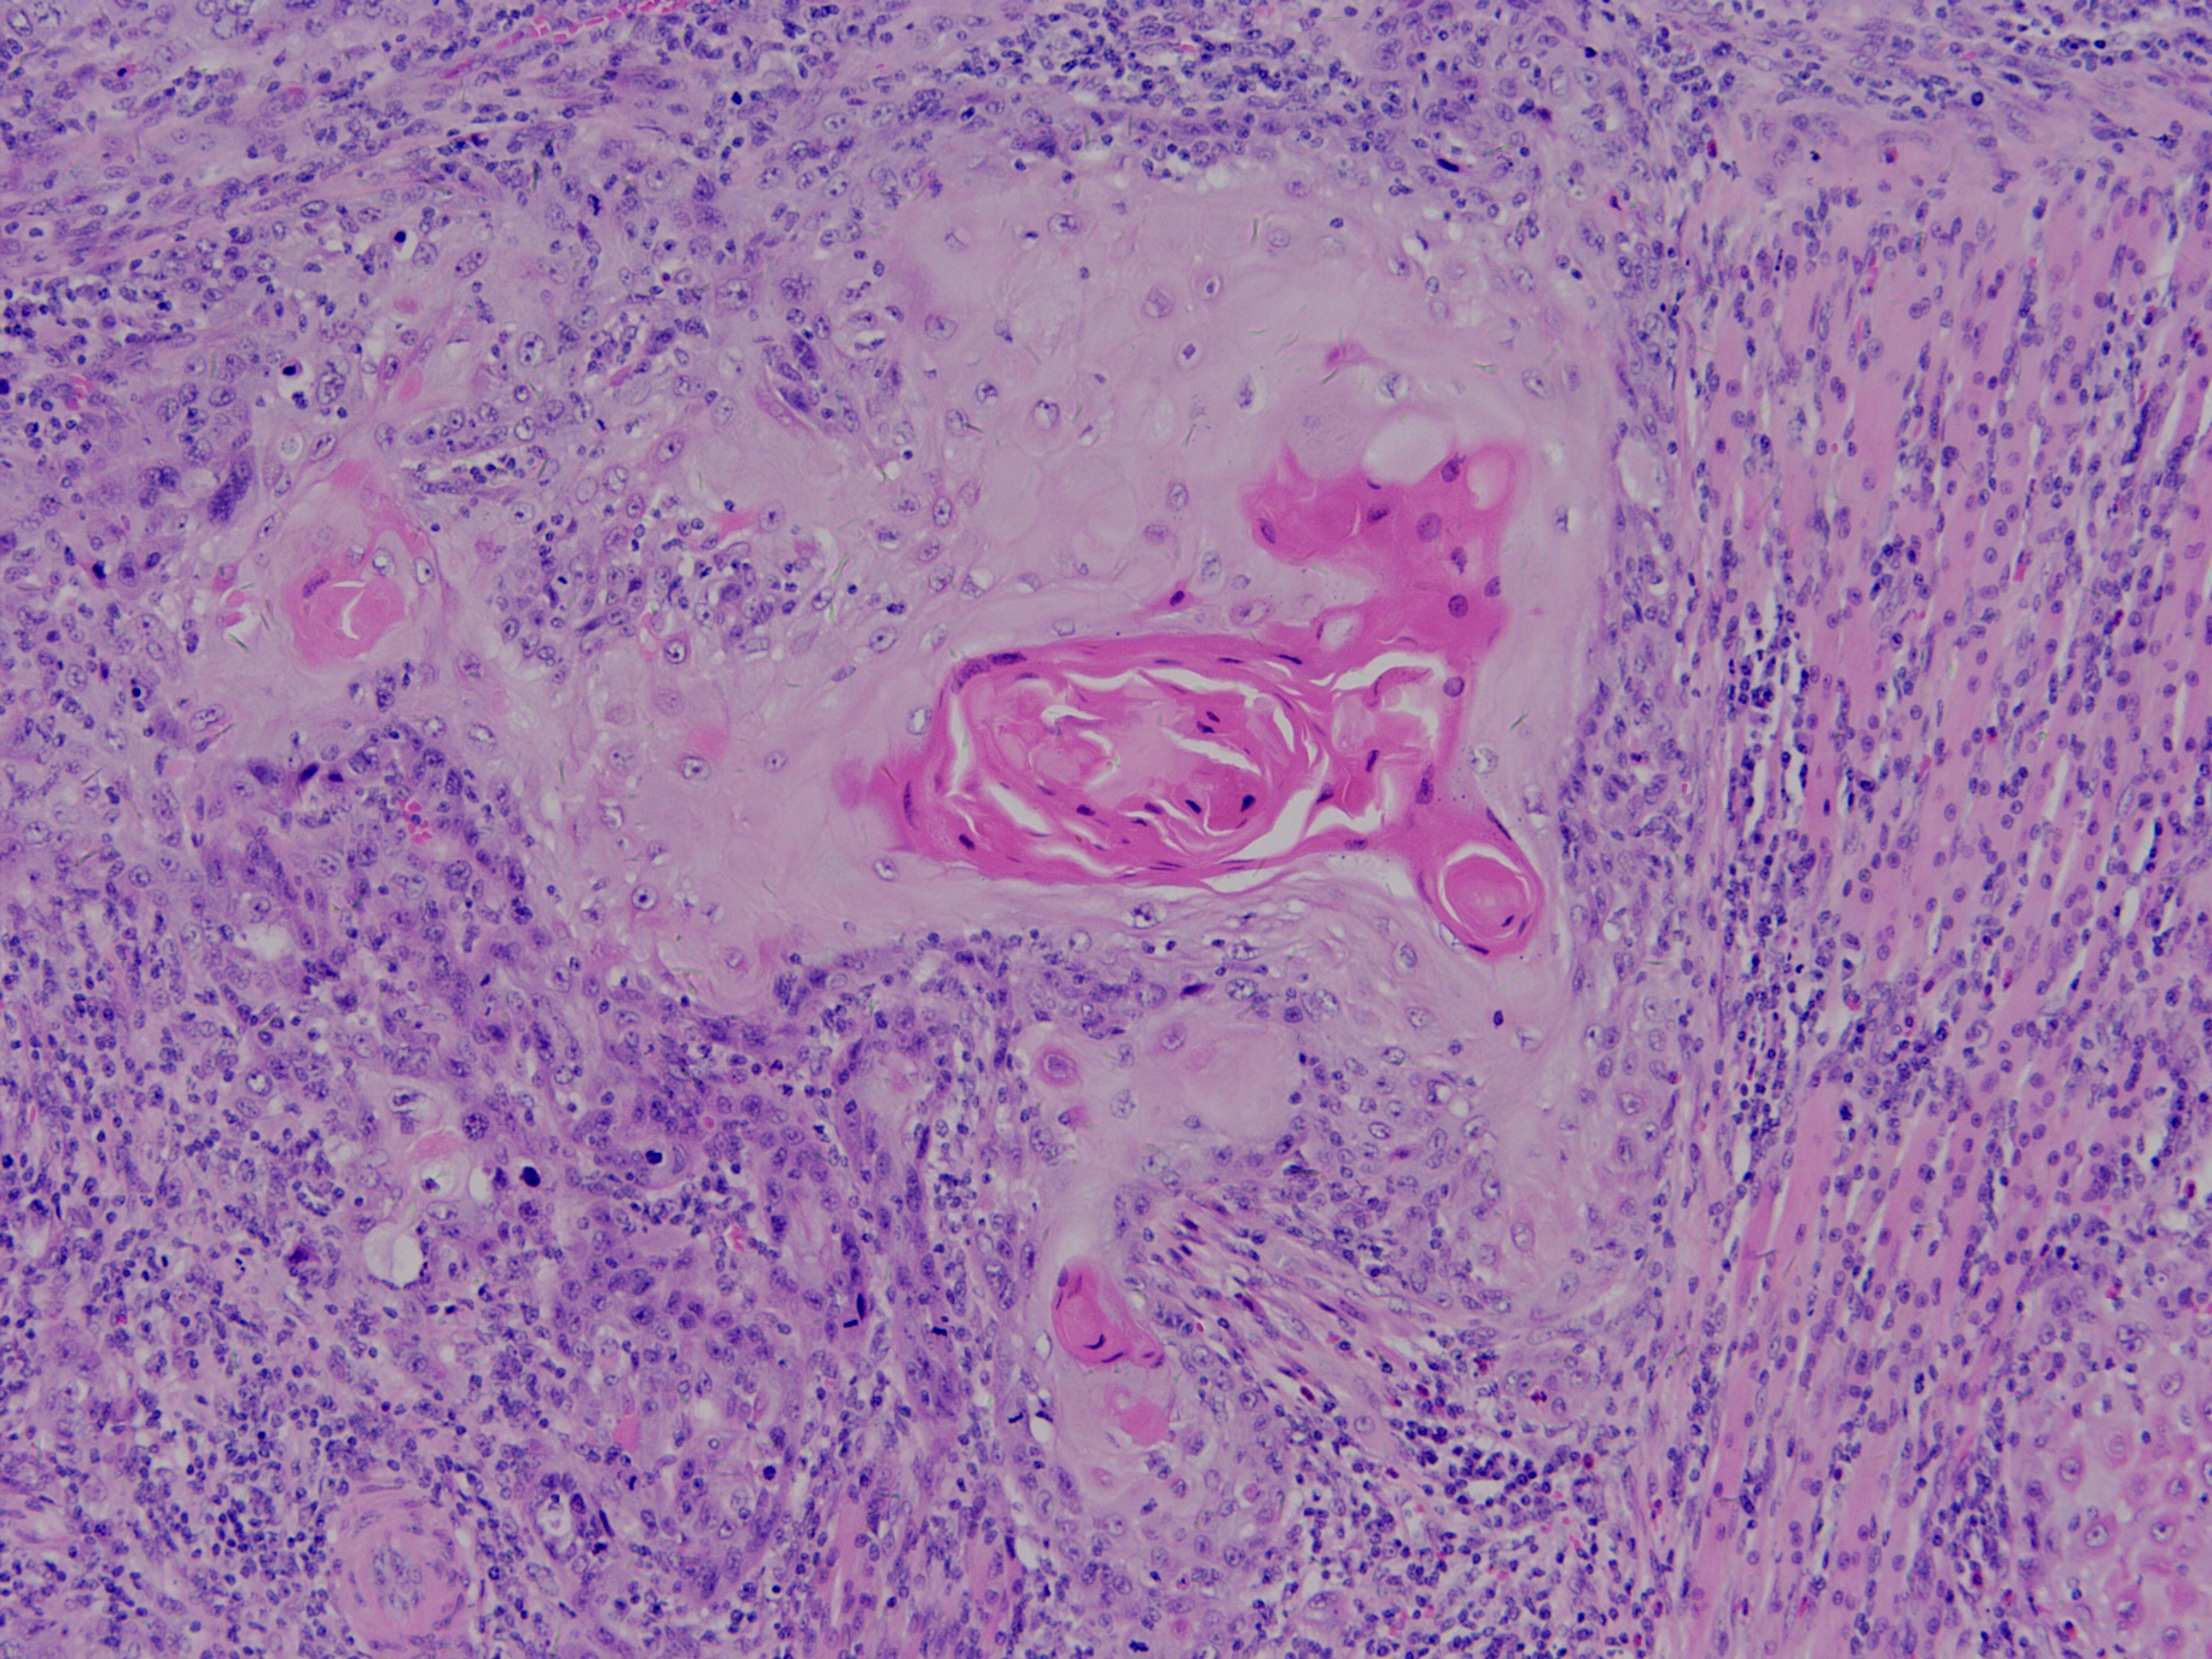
View 1: total magnification 100×.
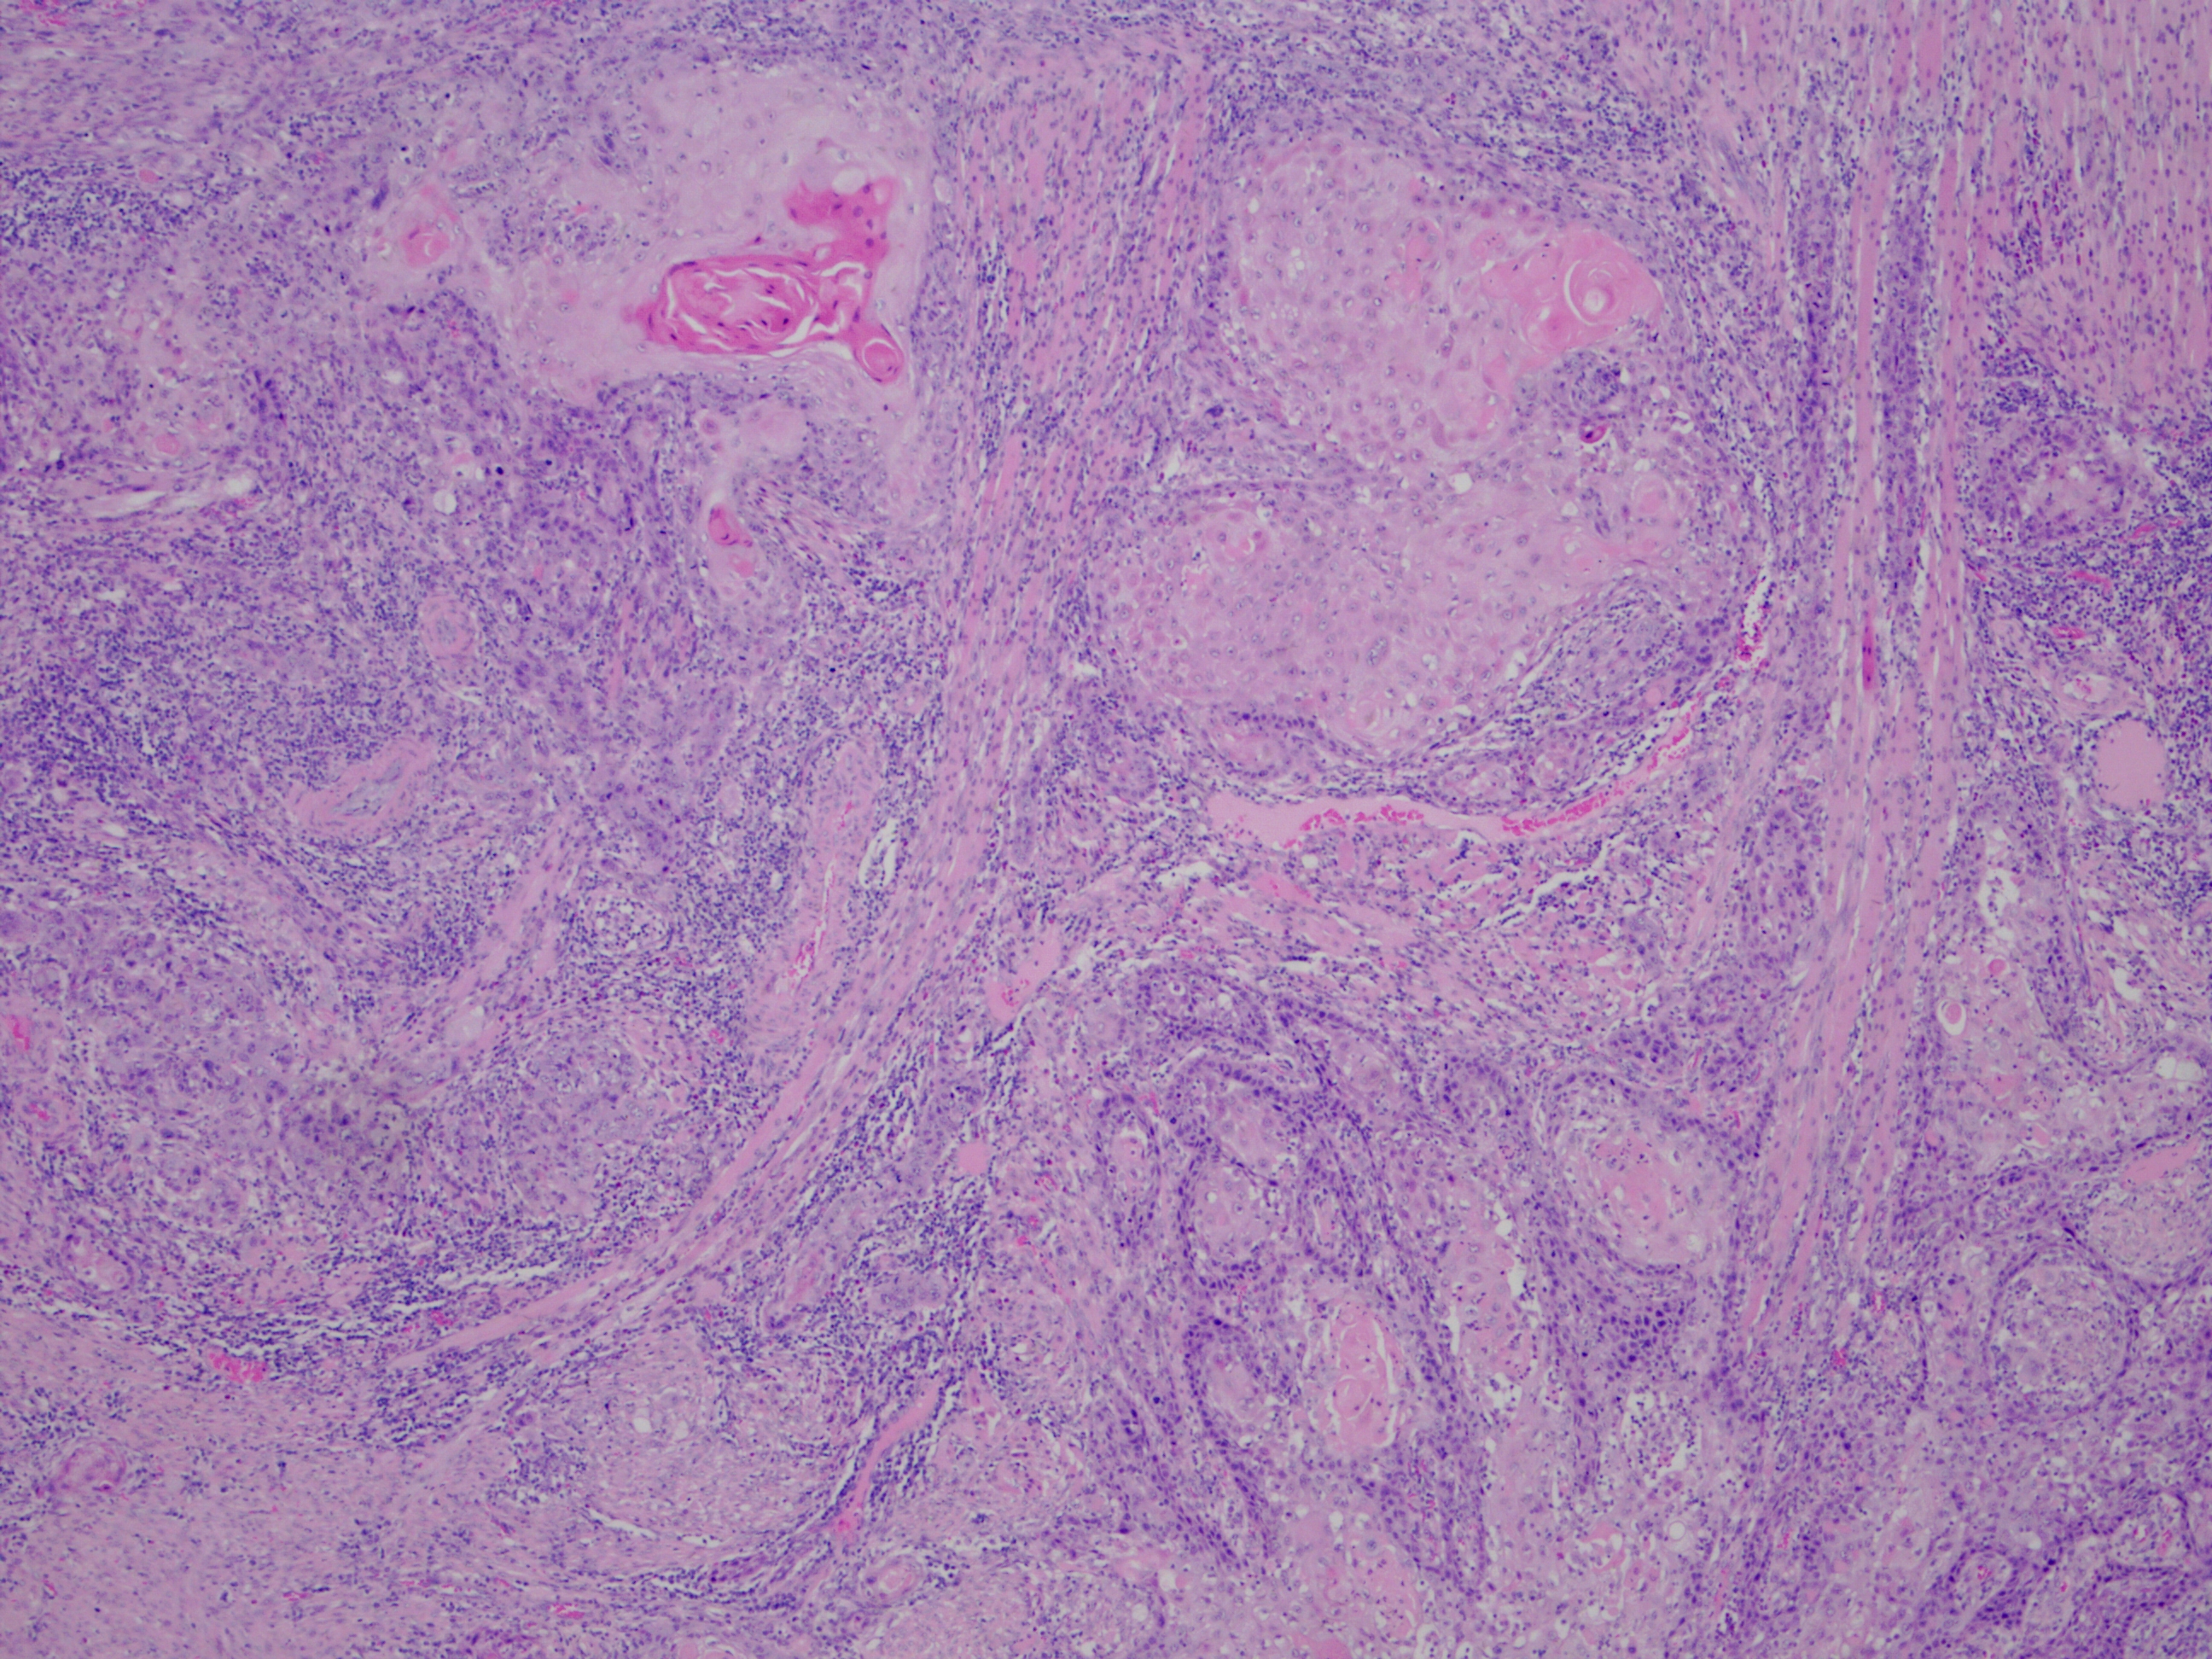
View 2: total magnification 40×.
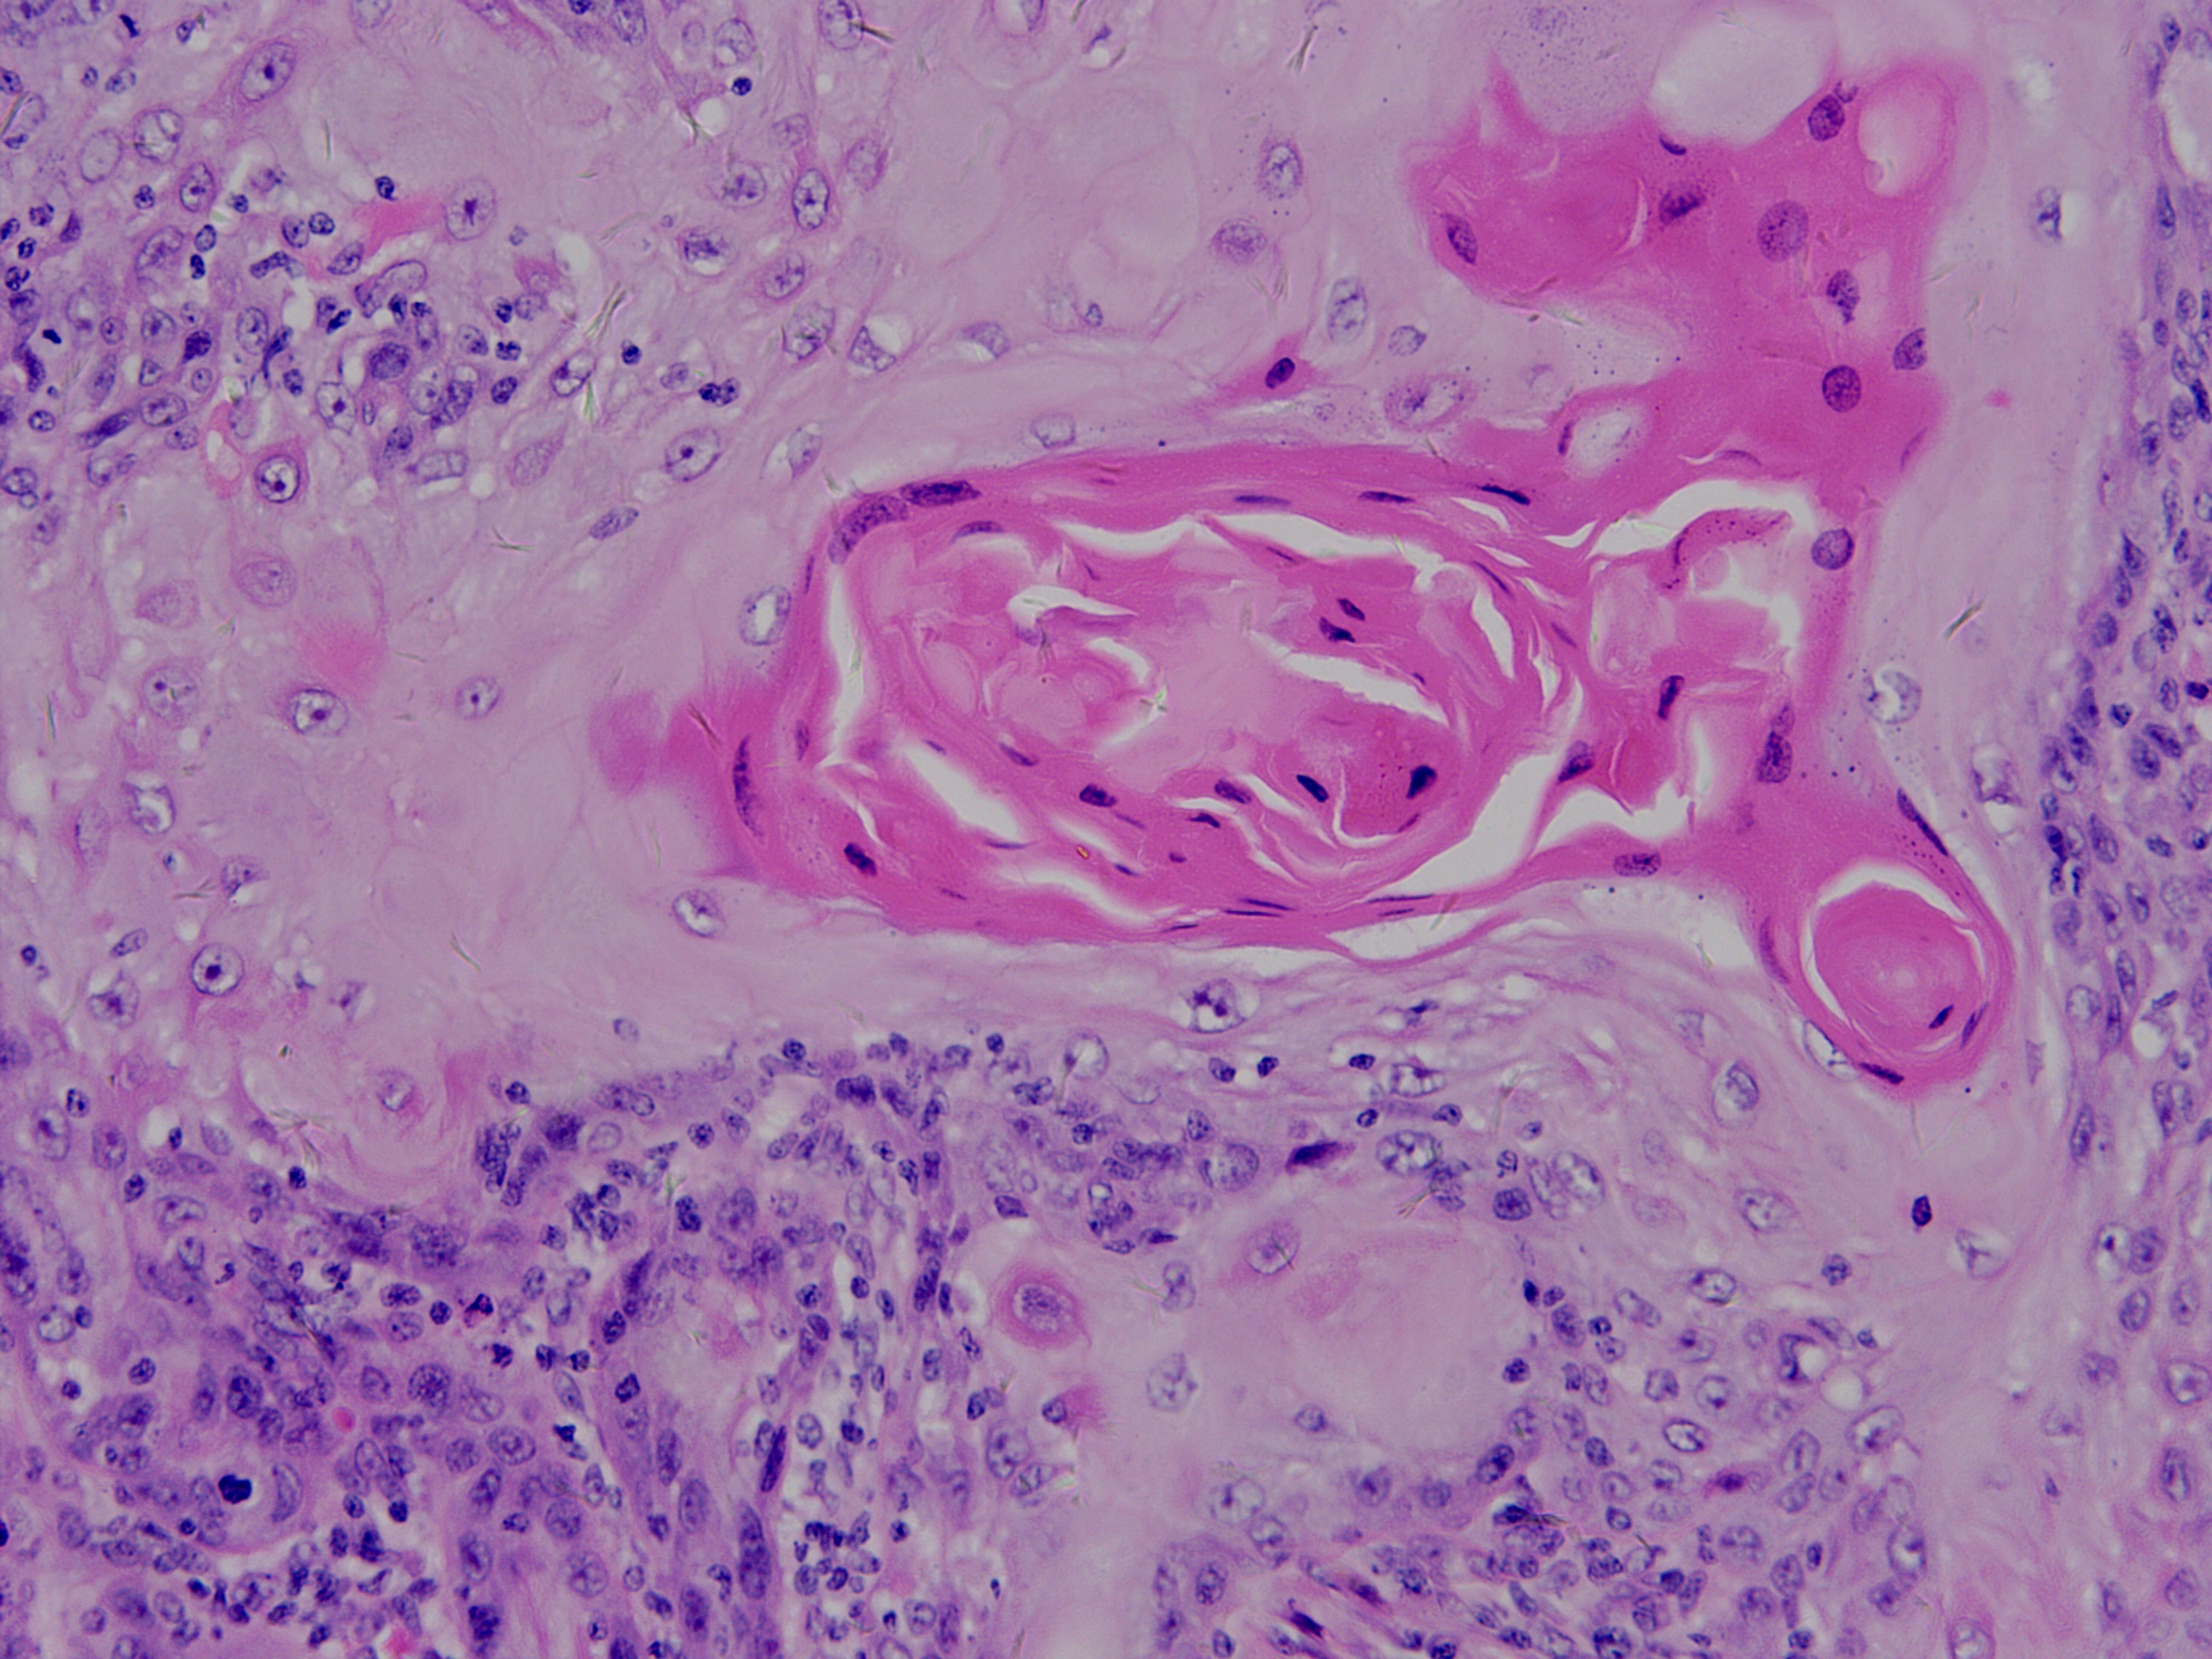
View 3: total magnification 200×.
Formalin-fixed, paraffin-embedded tissue from the tongue, stained with H&E; three views of one area from the center of the lesion.
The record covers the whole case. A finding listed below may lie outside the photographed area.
Pathology gave a diagnosis of poorly differentiated oral squamous cell carcinoma. The record notes regional lymph node metastasis. The record shows no perineural invasion or intravascular tumor emboli. The resection margin was recorded as clear of tumor.